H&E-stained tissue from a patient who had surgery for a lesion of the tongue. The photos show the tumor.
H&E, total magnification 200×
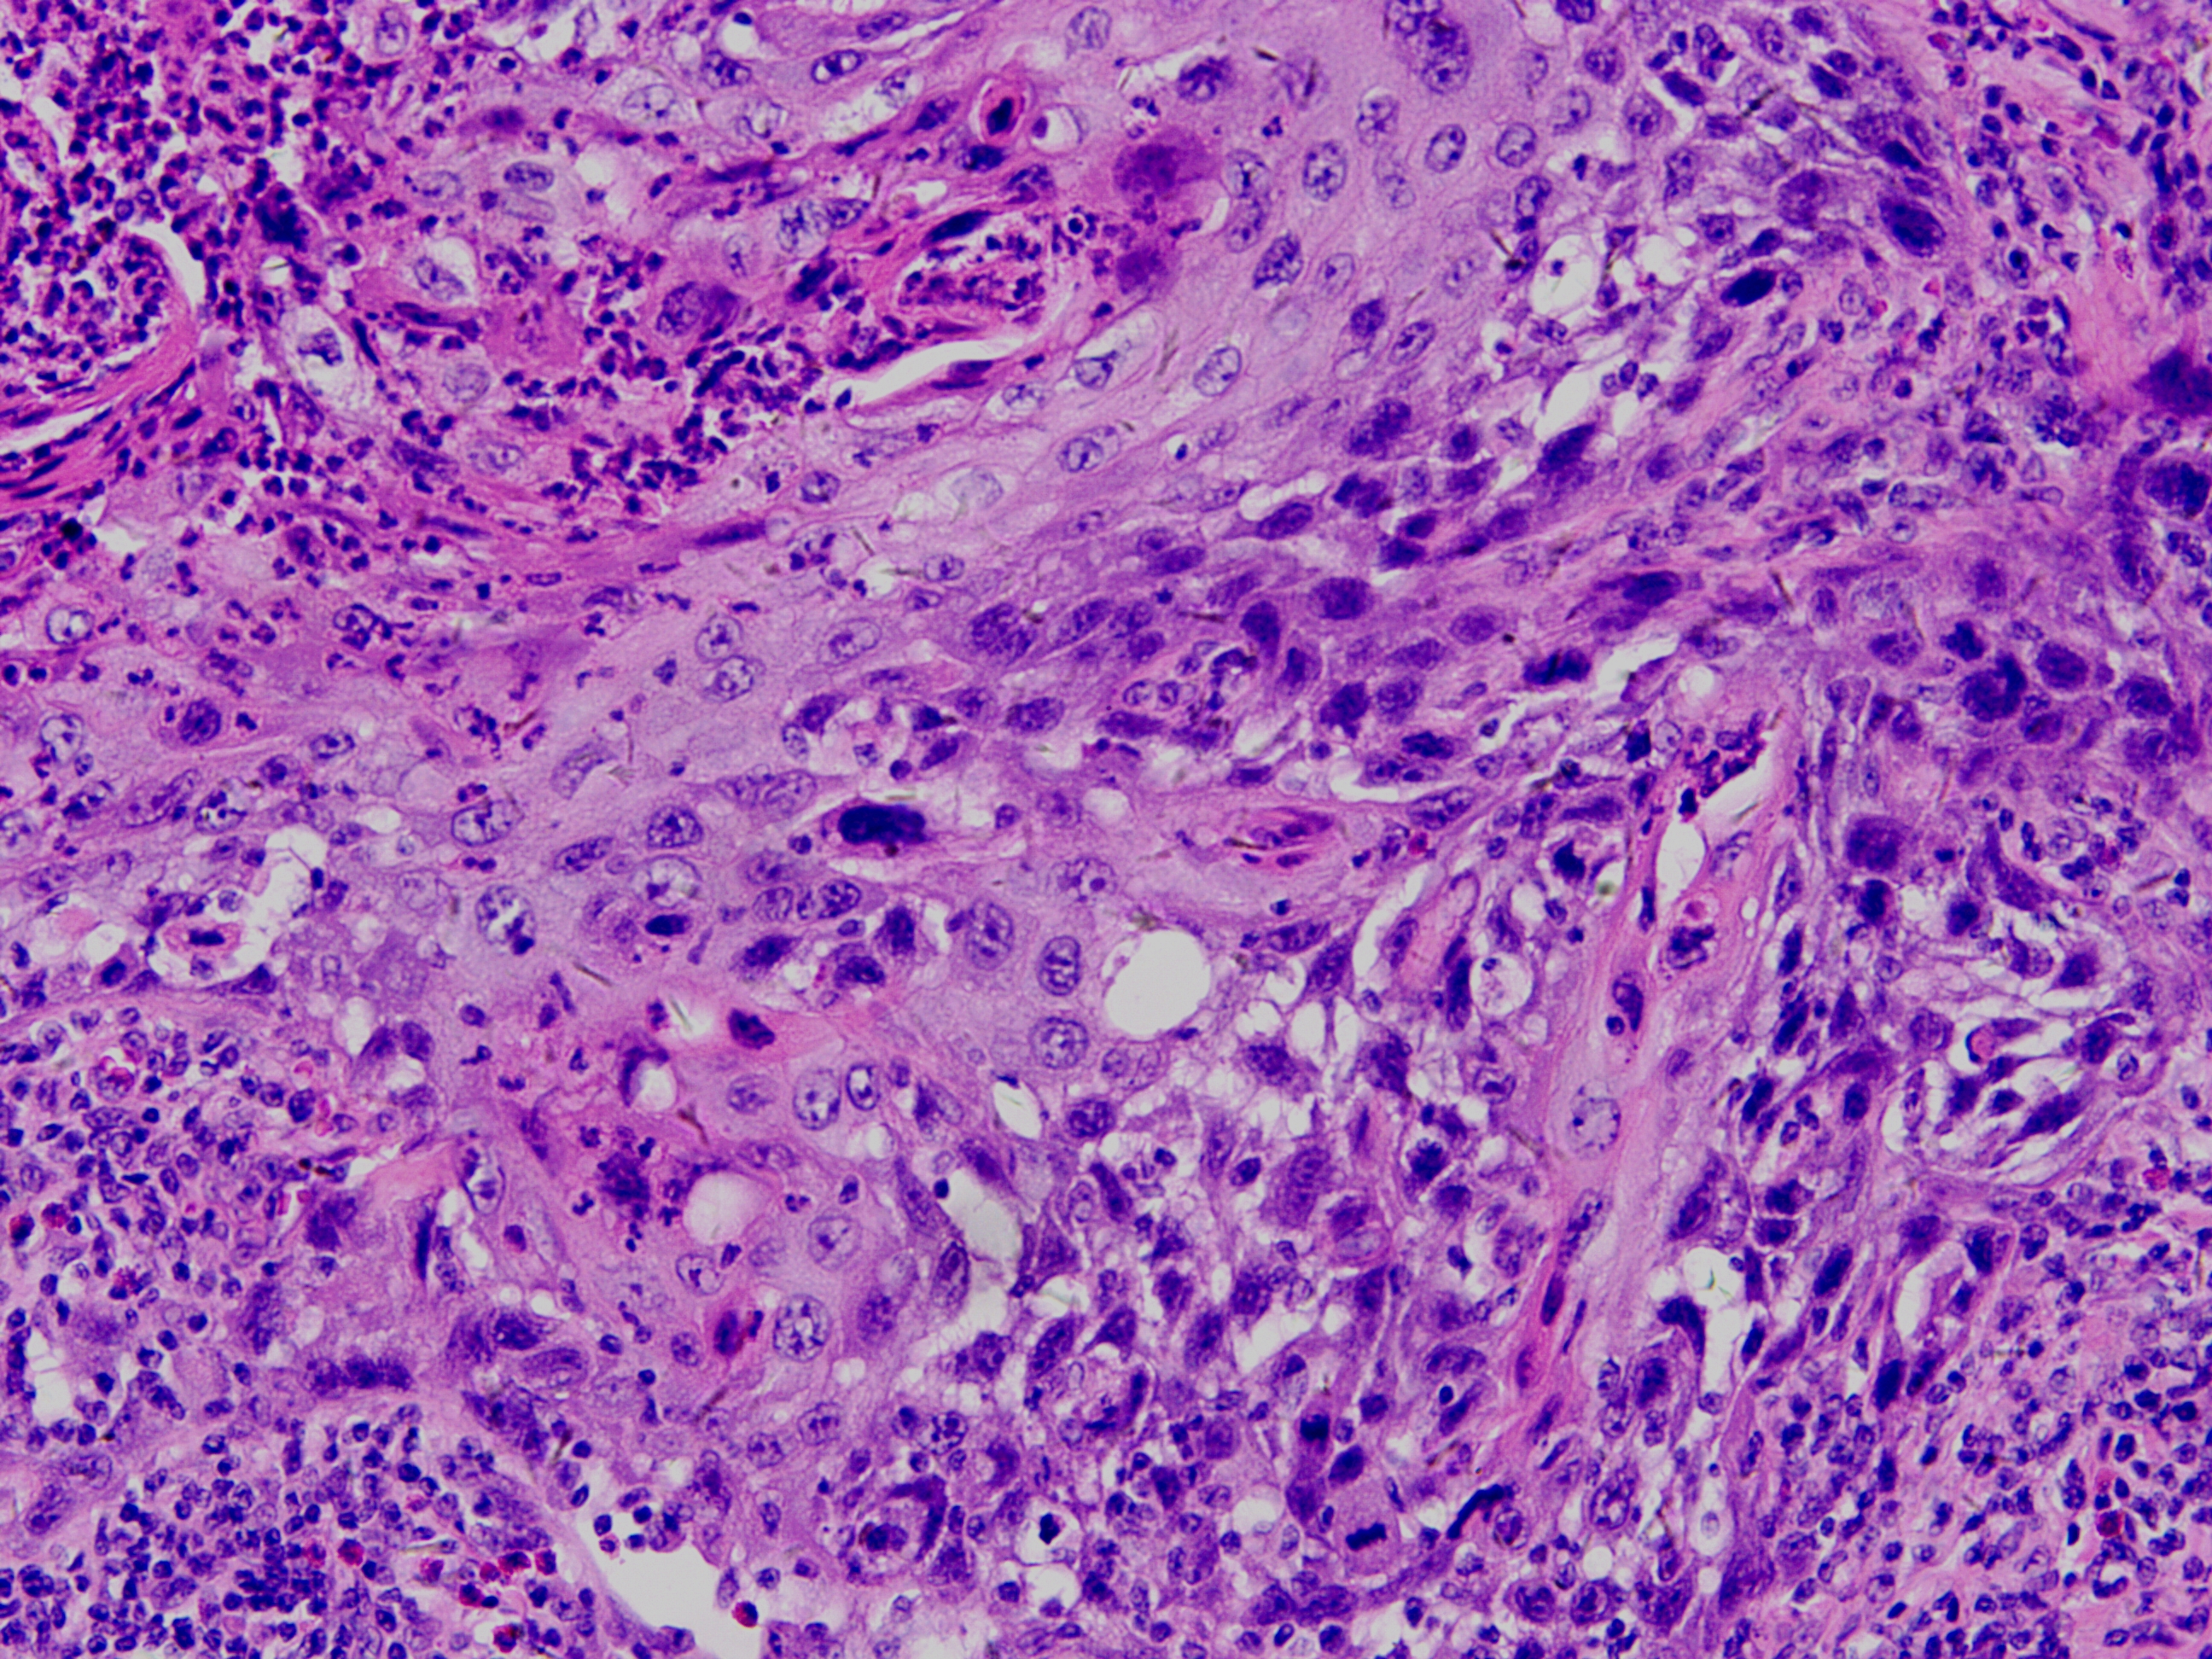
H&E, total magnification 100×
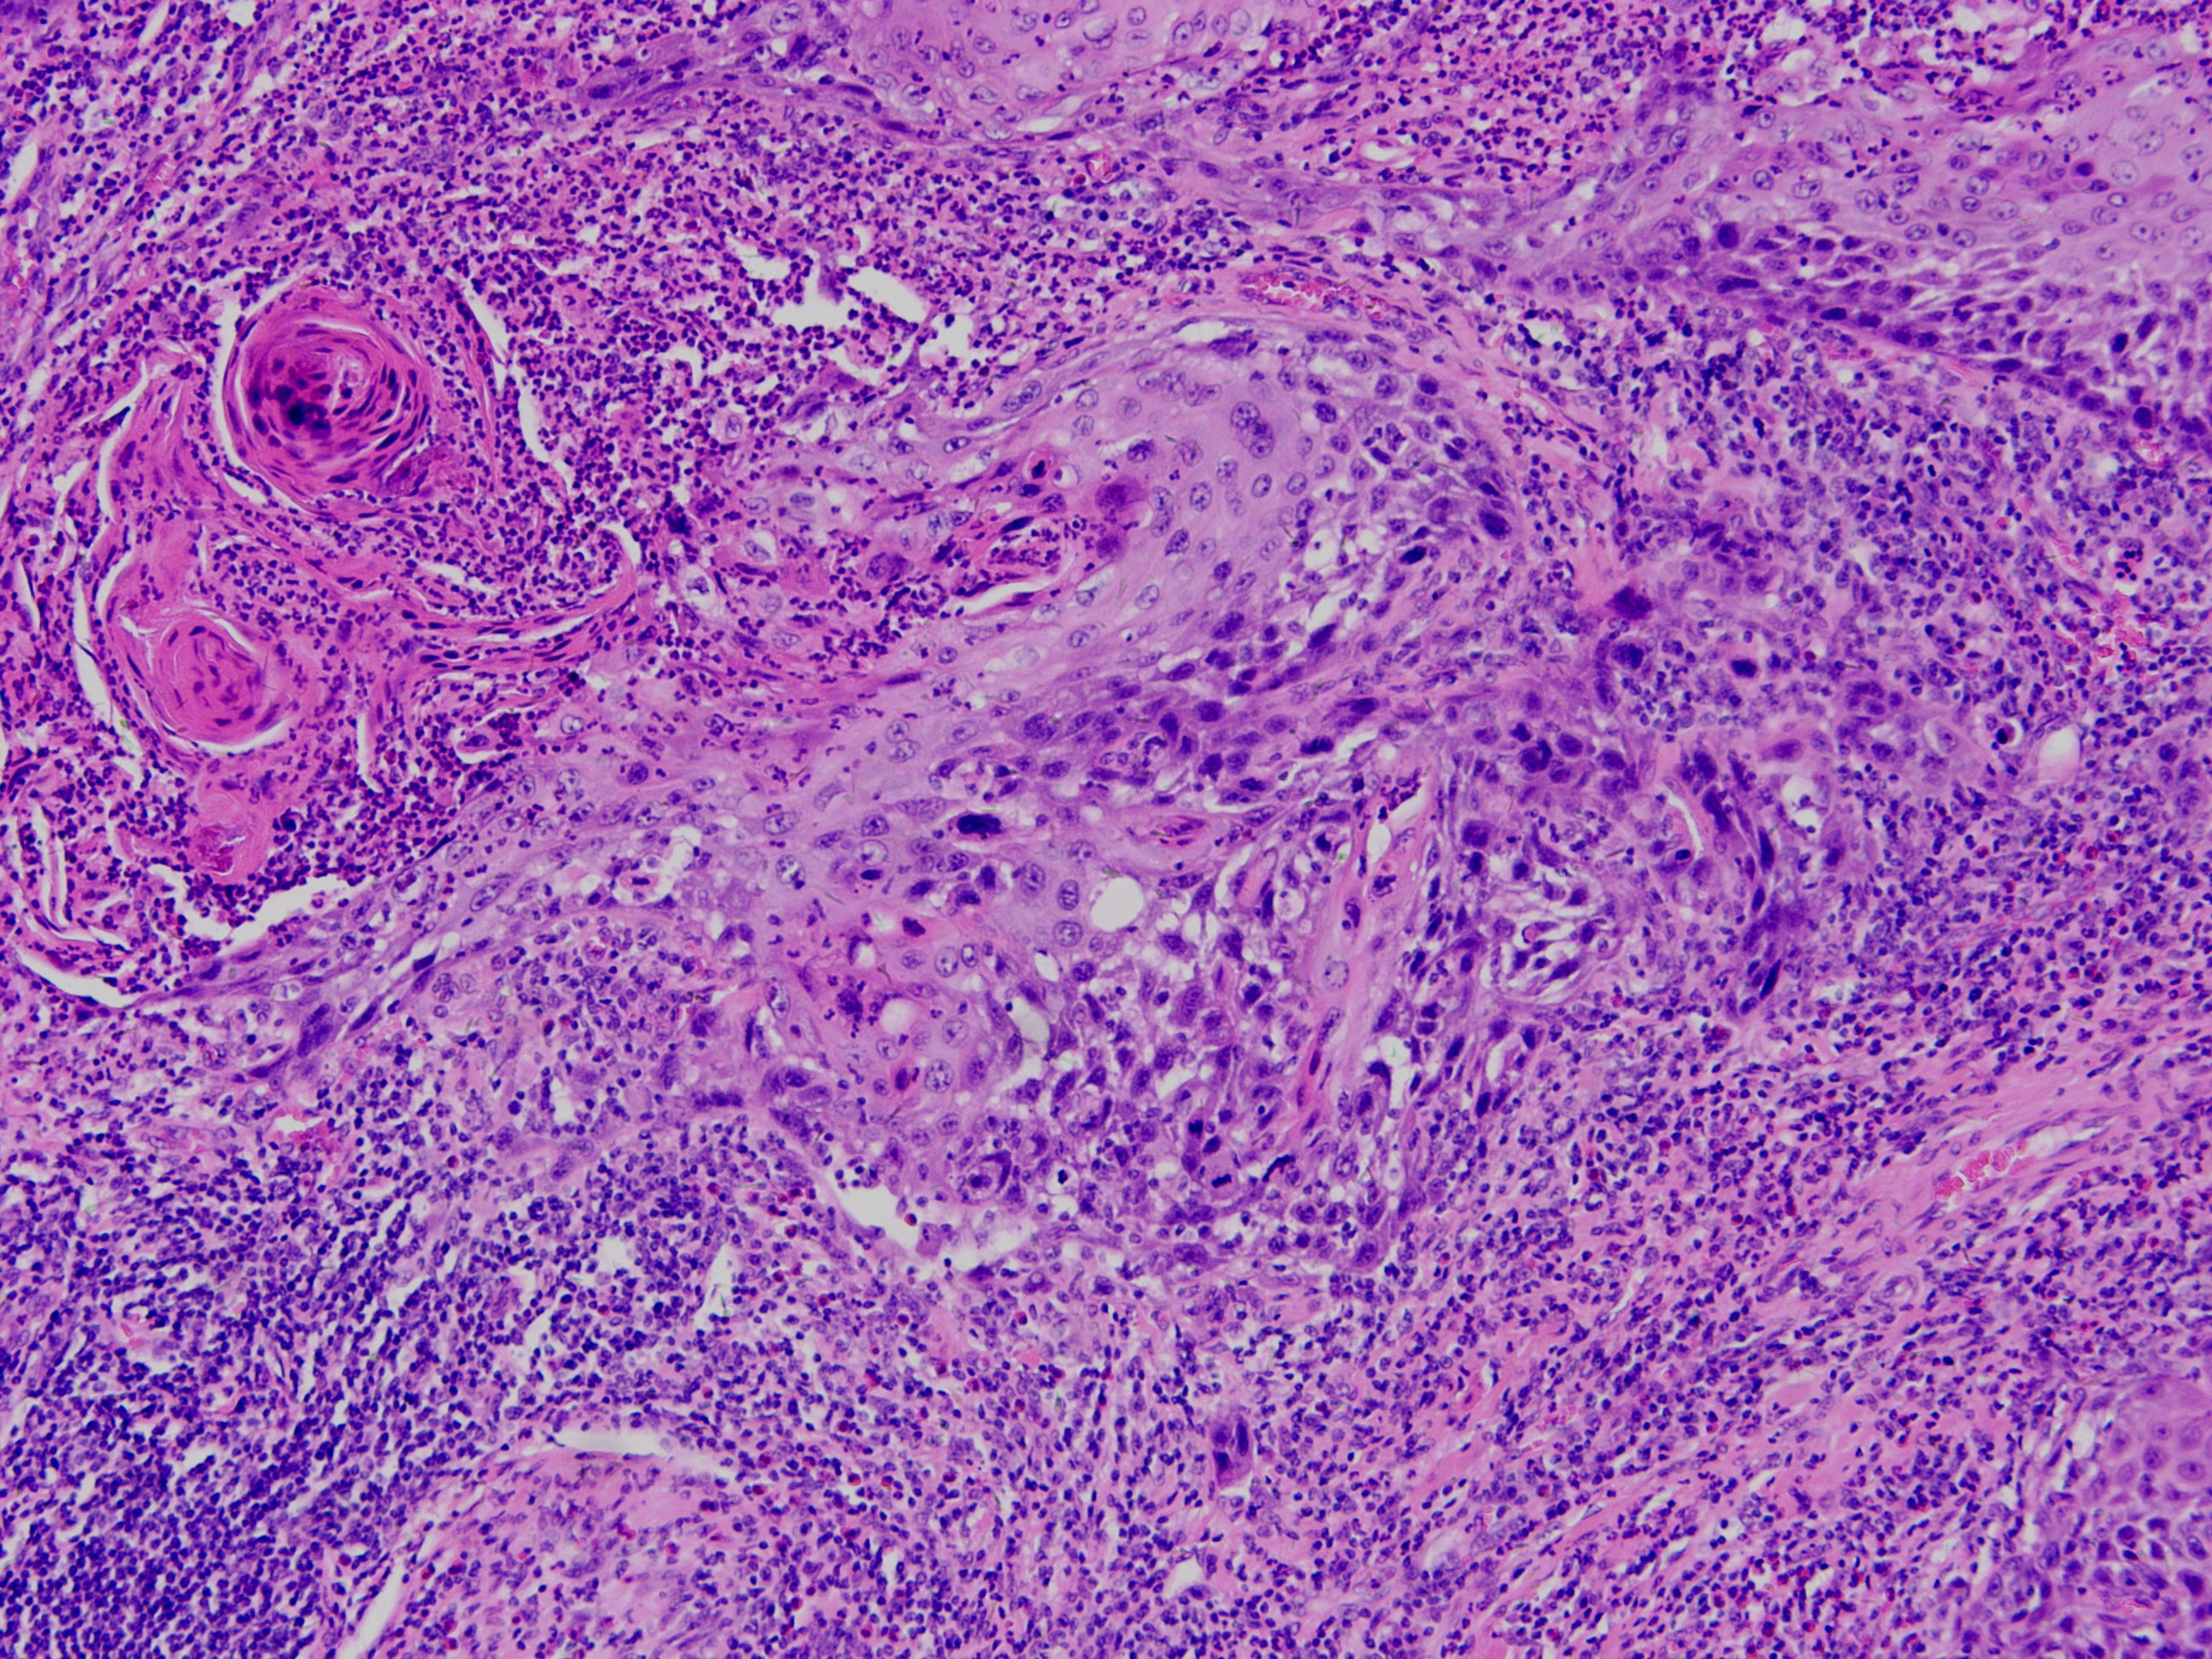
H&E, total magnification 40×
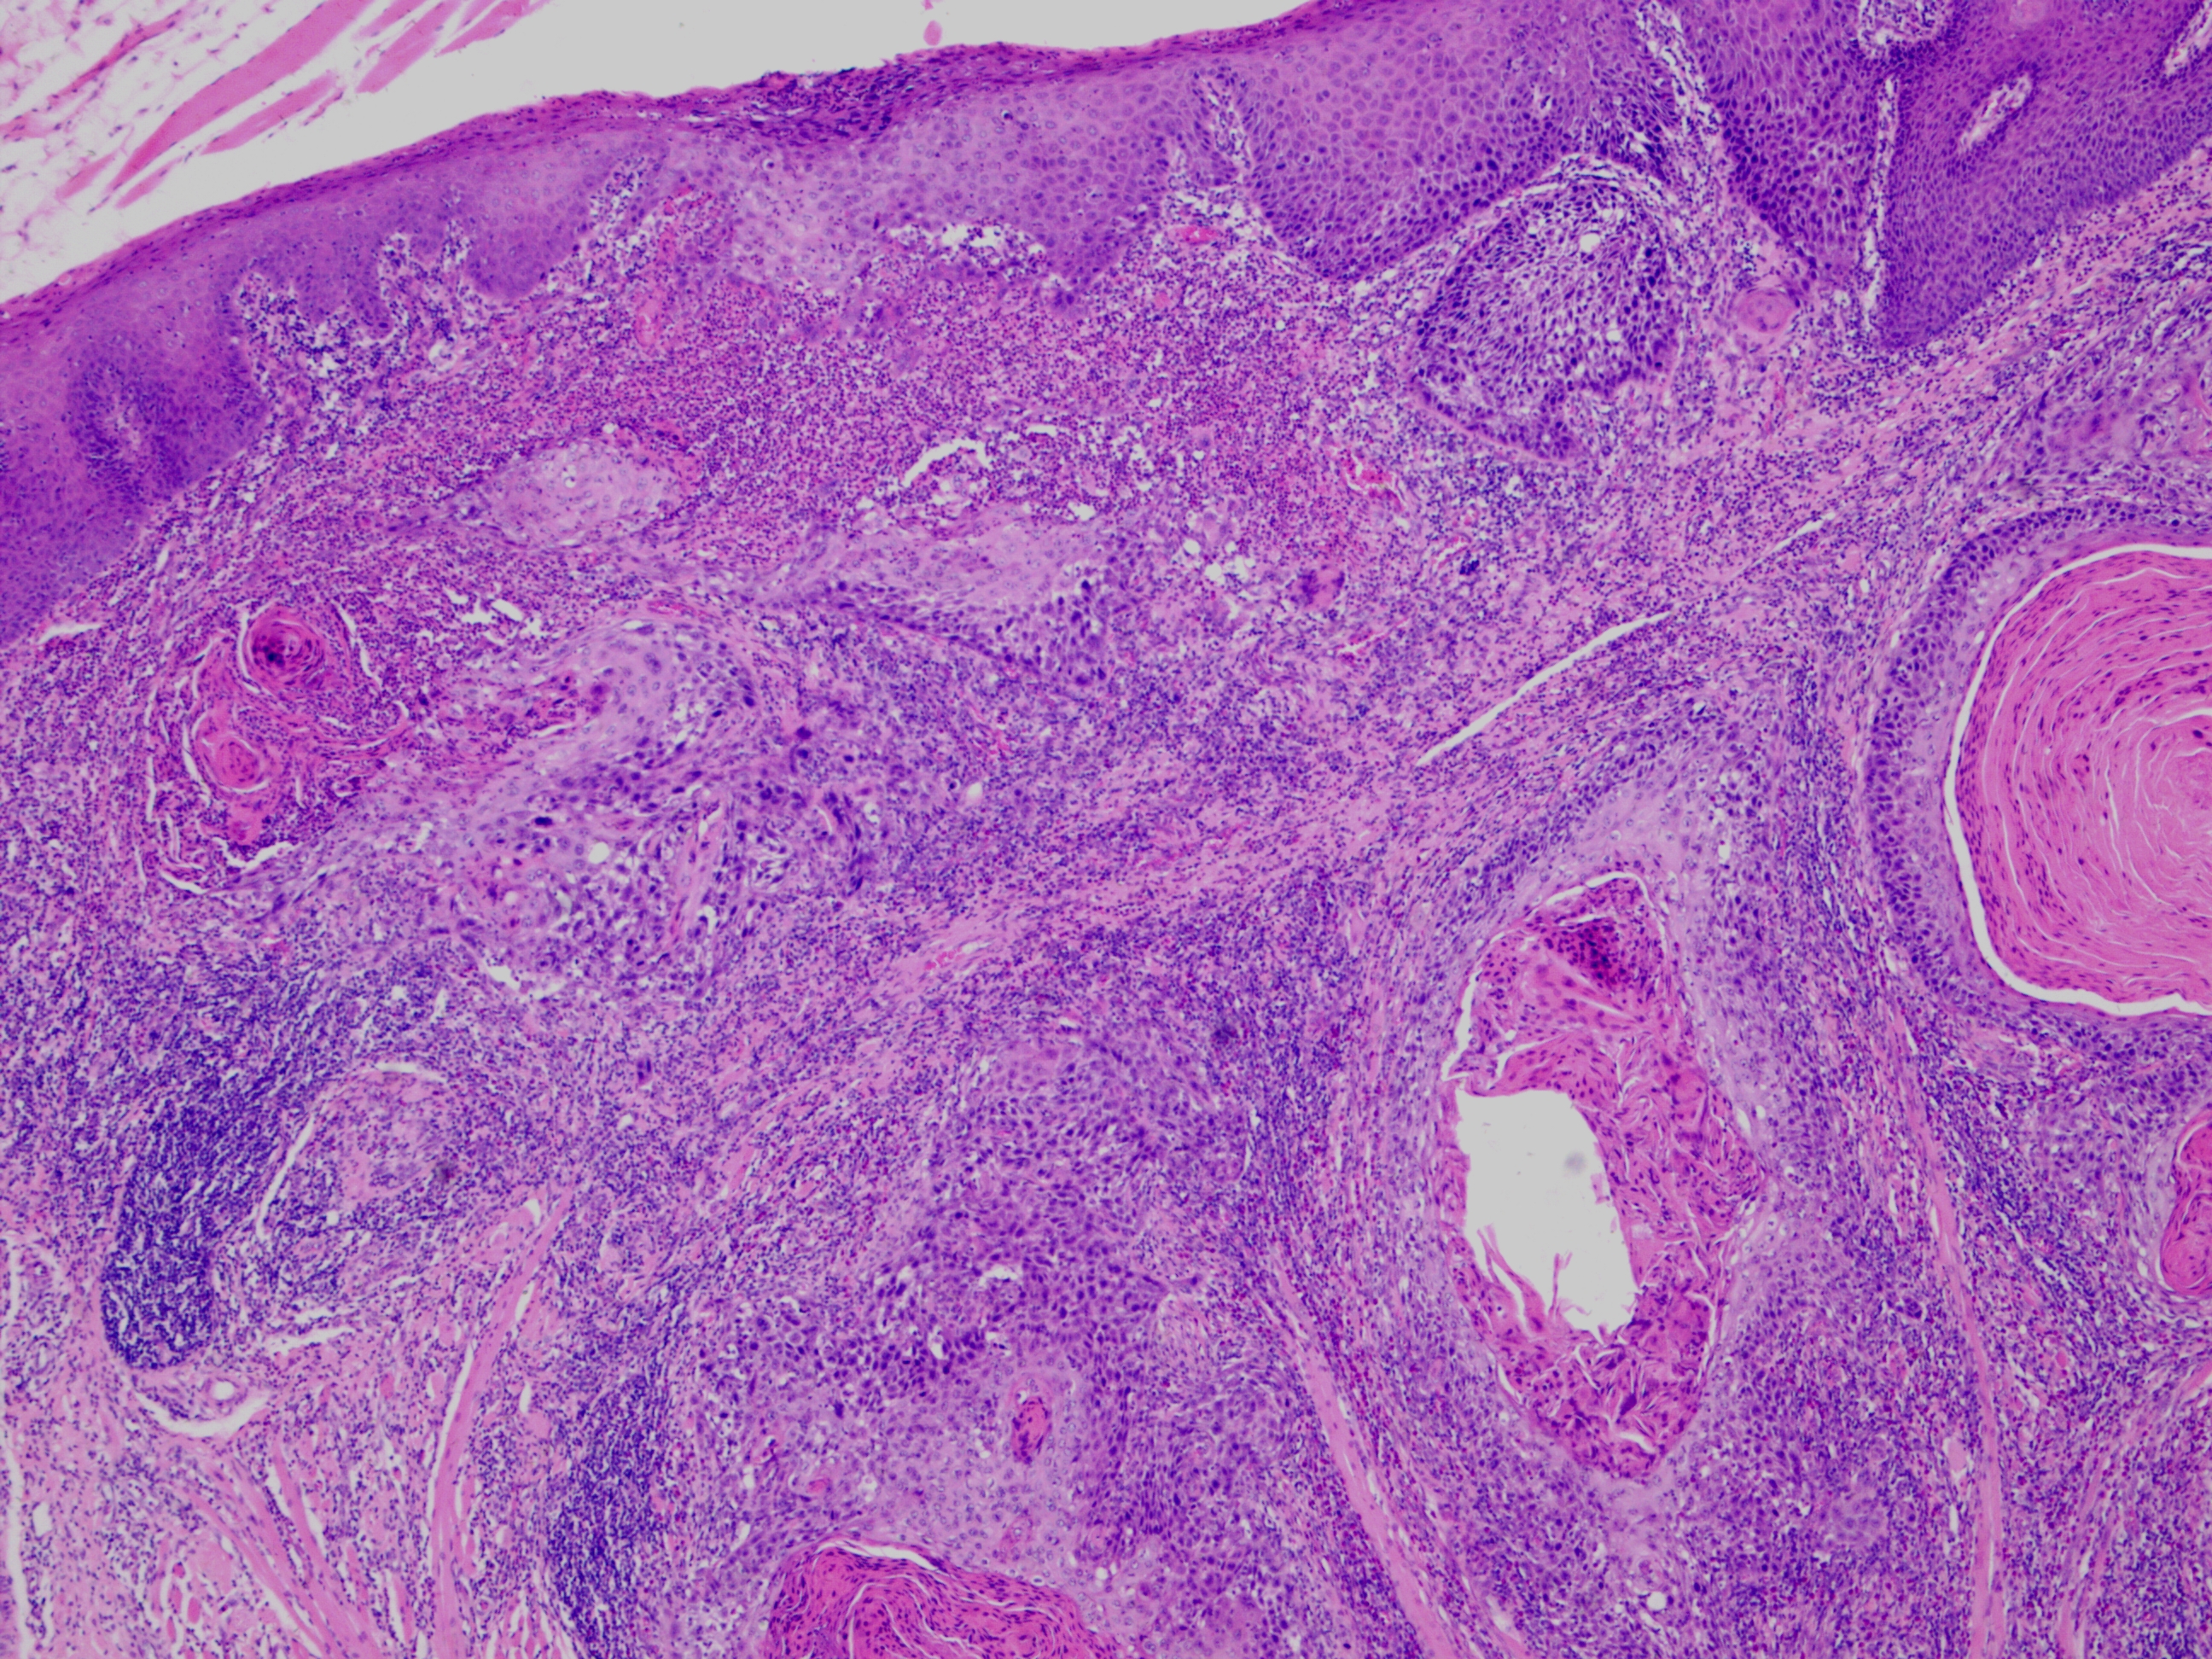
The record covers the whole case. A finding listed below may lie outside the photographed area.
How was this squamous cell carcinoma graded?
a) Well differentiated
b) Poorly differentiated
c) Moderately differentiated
Well differentiated (option a).
No evidence of perineural invasion, intravascular tumor emboli or metastasis to head and neck lymph nodes is recorded. The surgical margin was negative.